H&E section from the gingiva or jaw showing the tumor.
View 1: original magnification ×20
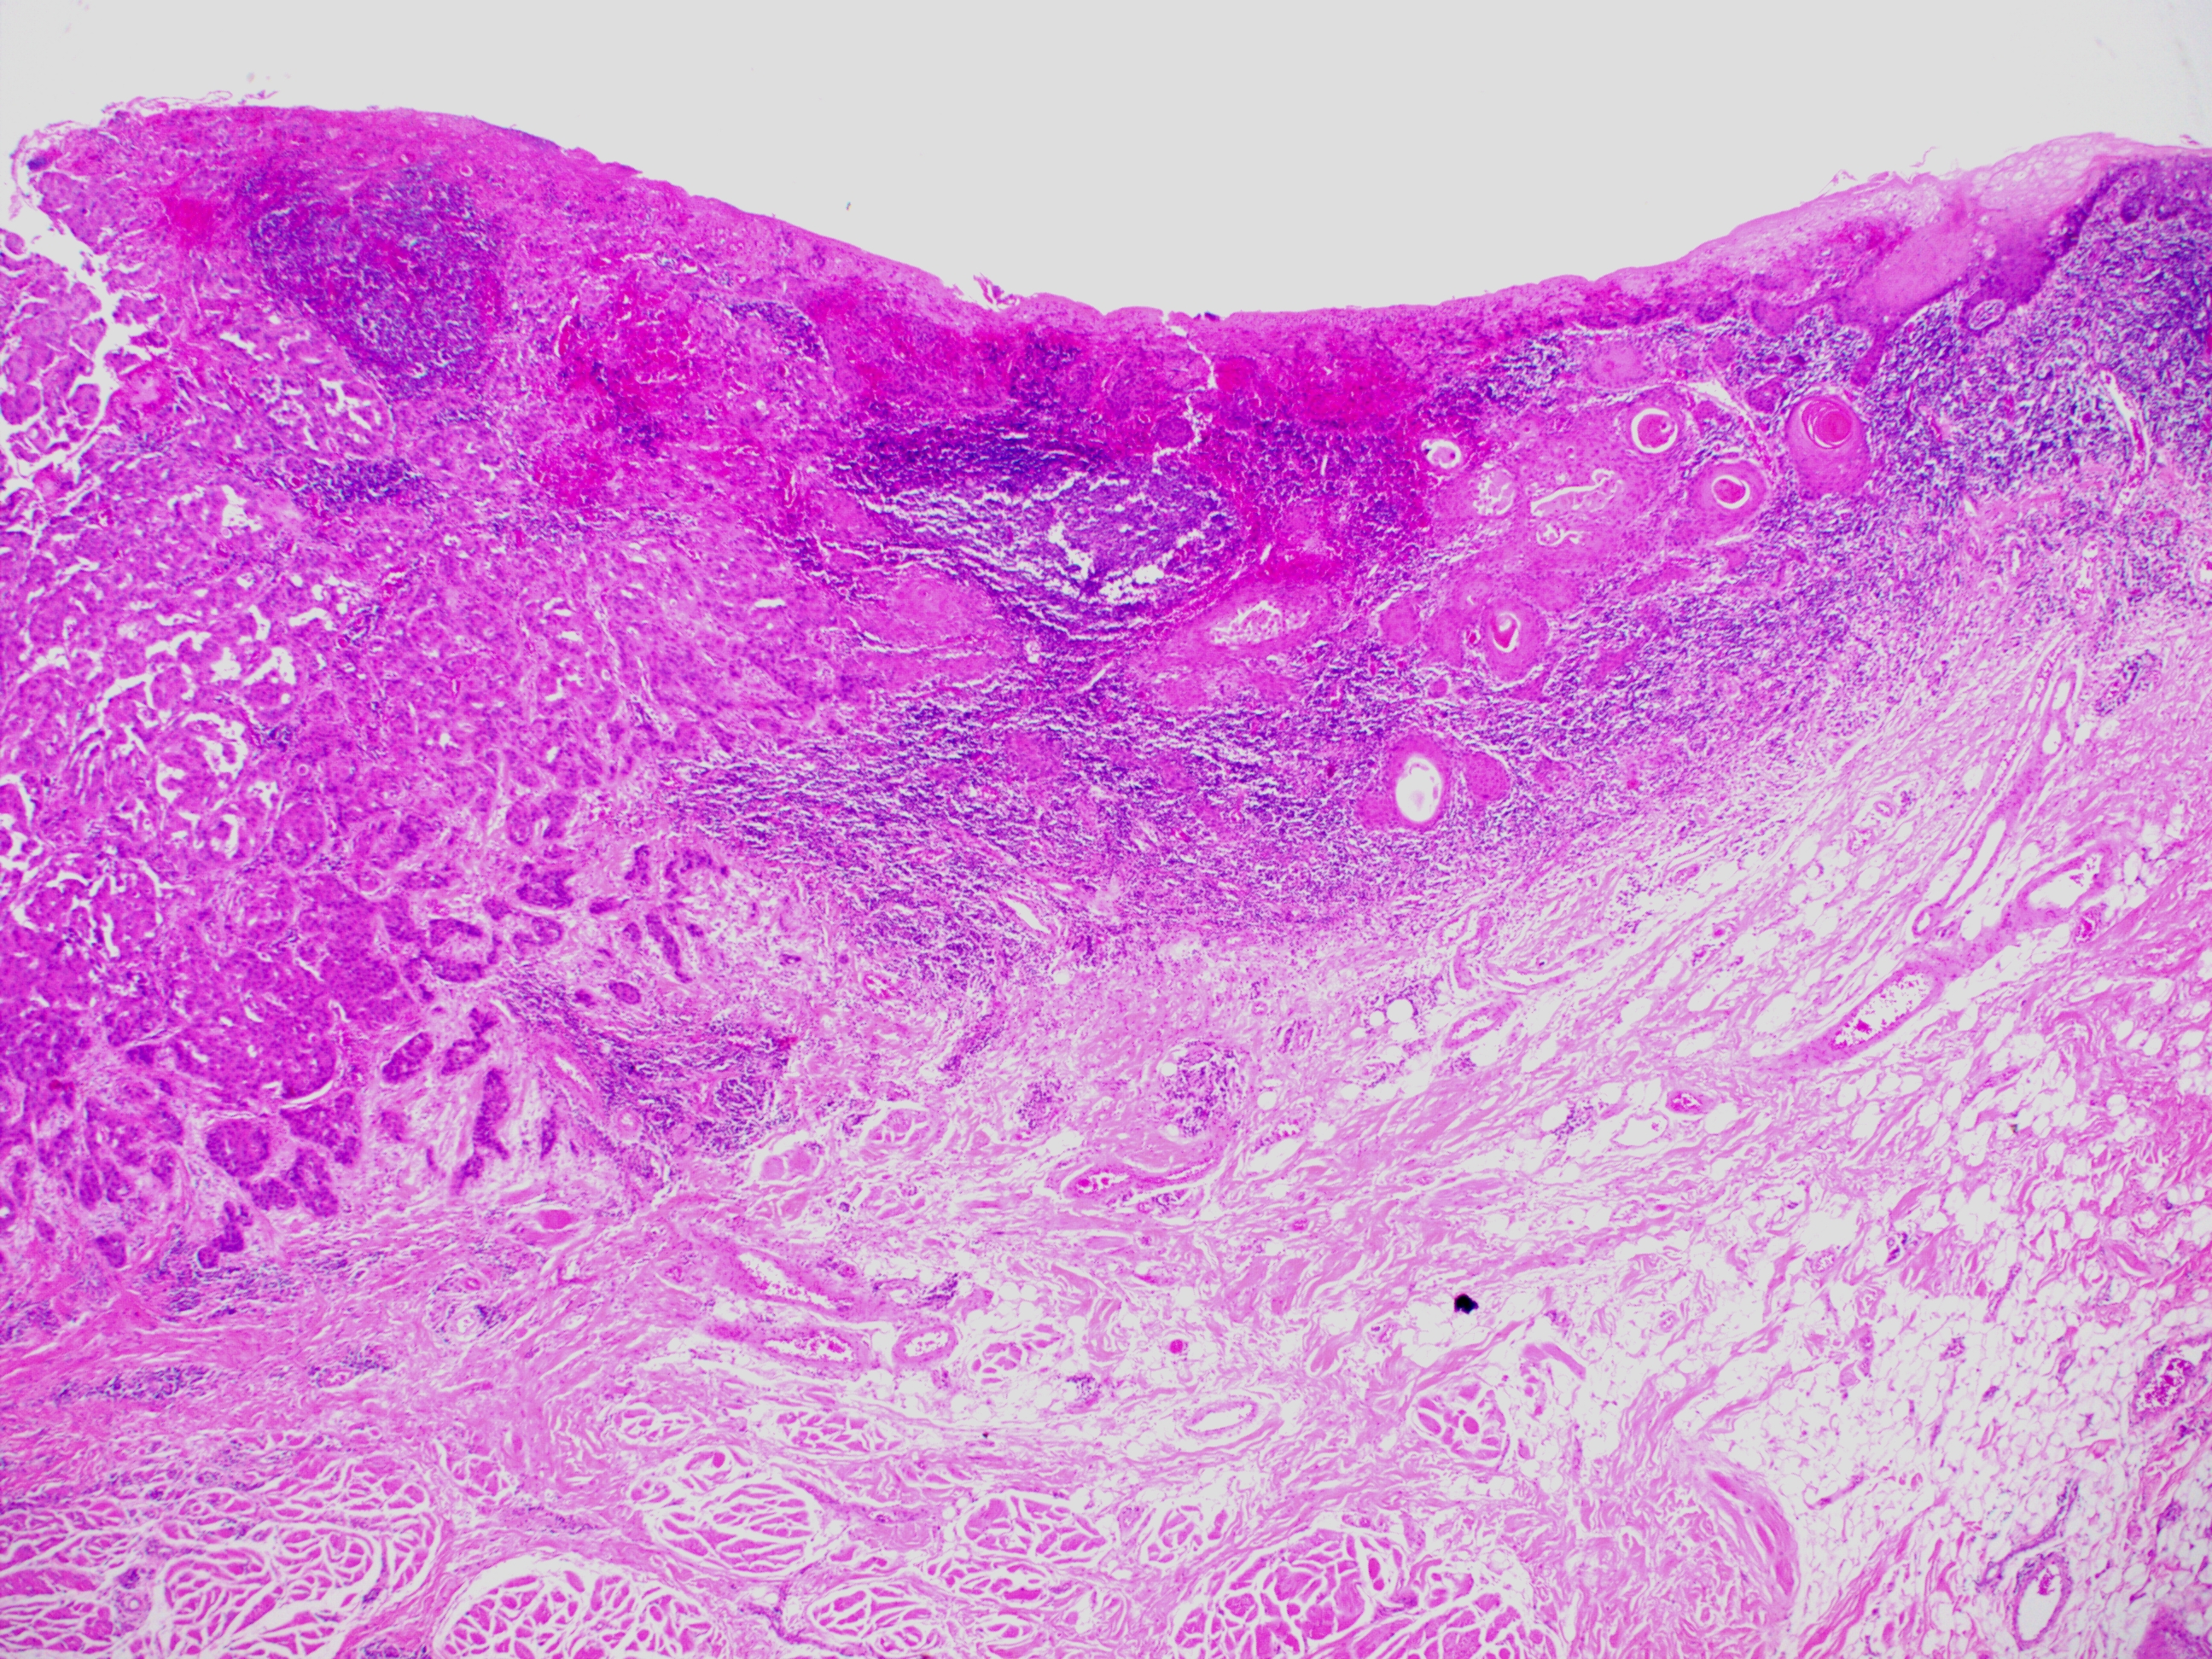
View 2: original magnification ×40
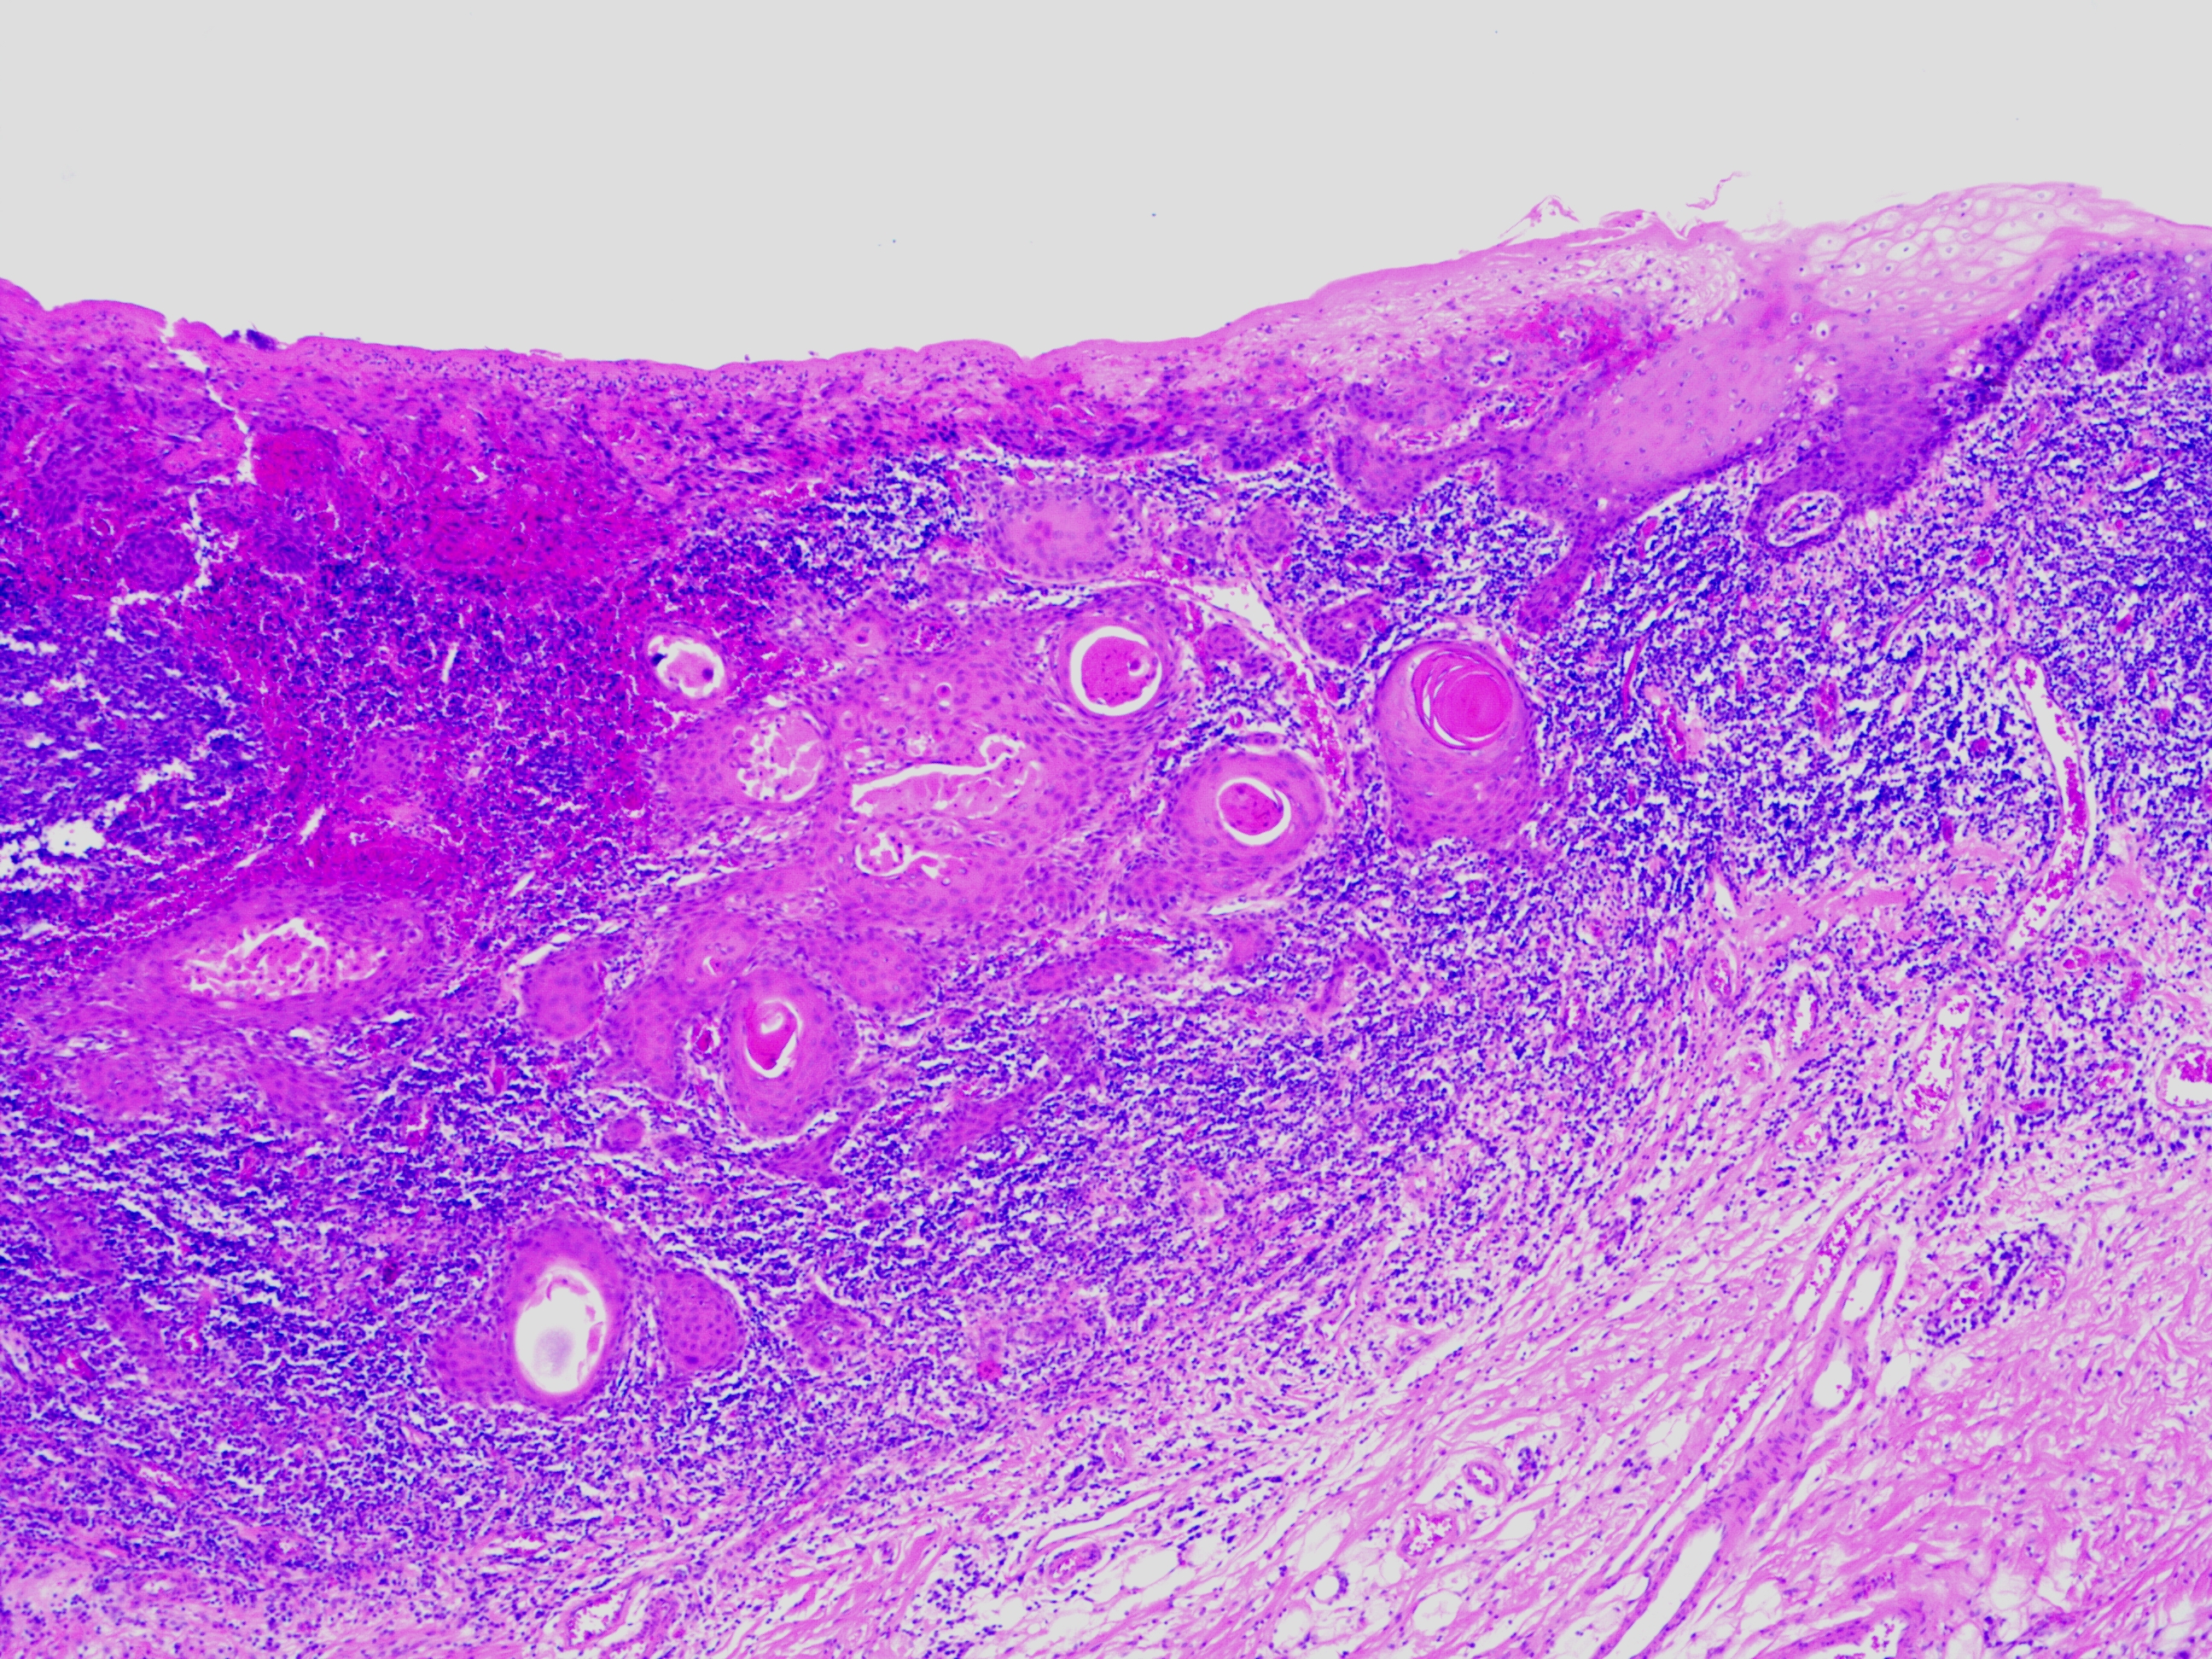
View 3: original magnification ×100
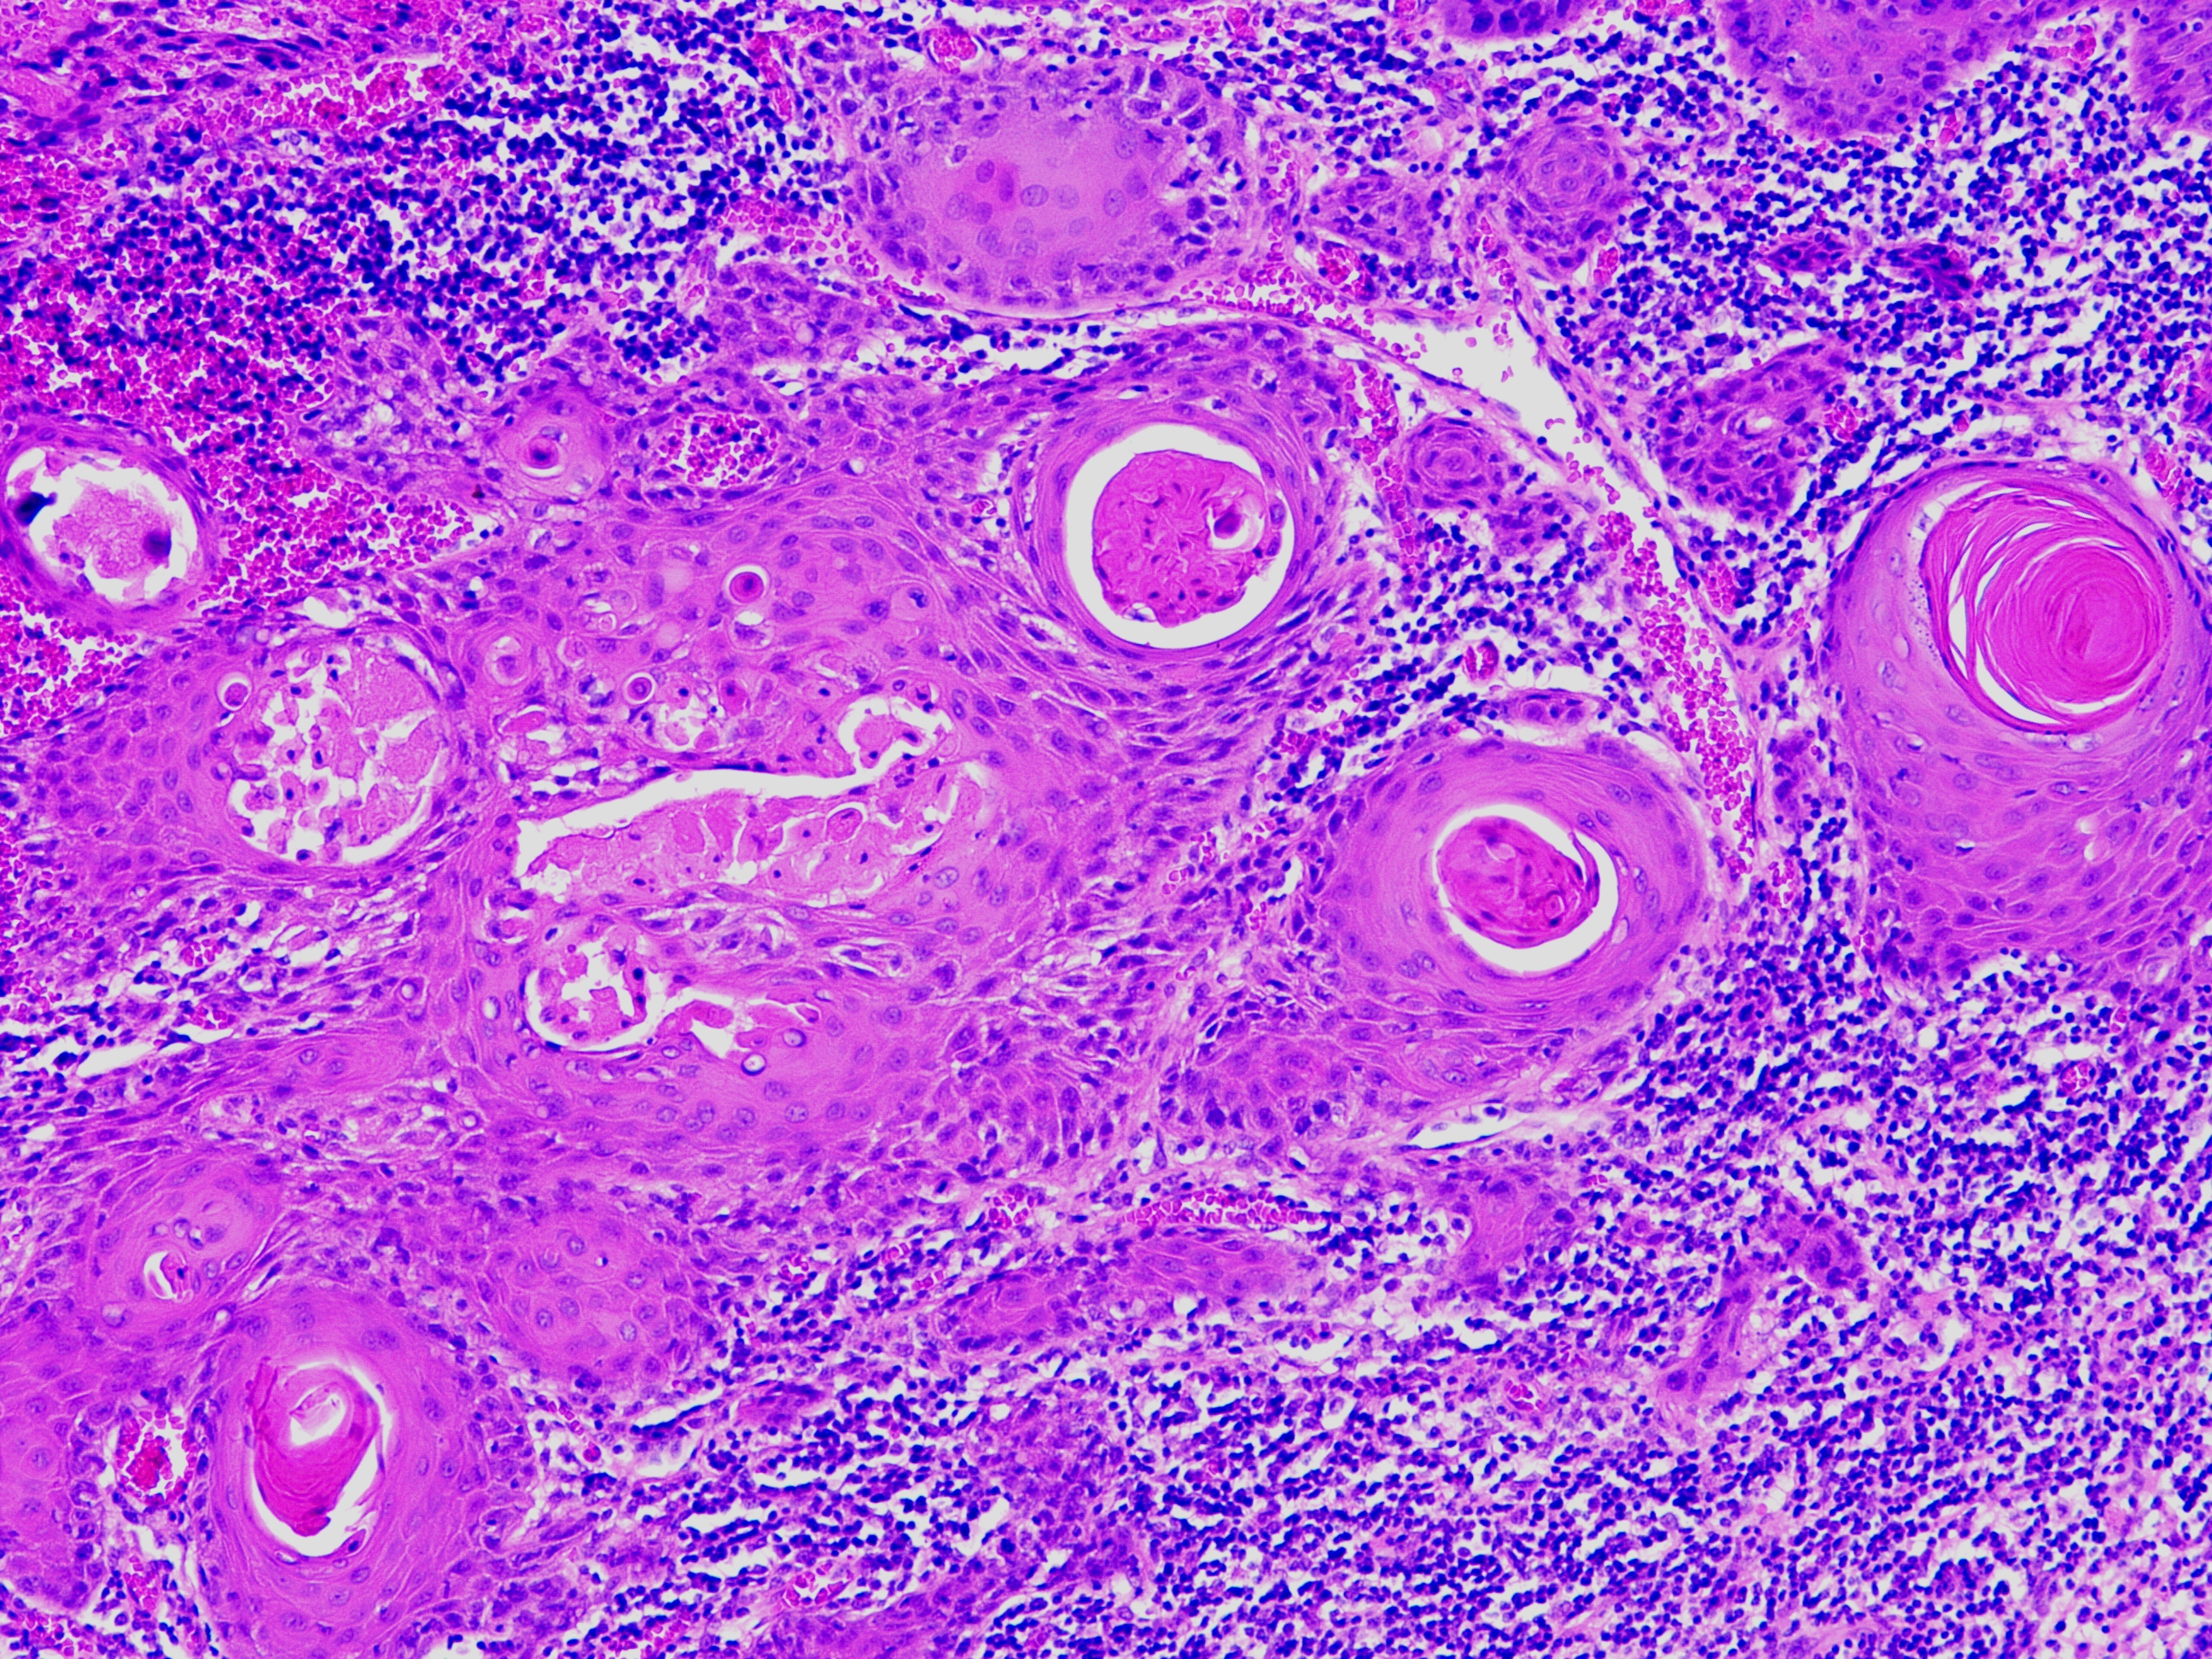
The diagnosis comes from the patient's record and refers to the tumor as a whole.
Diagnosis: squamous cell carcinoma